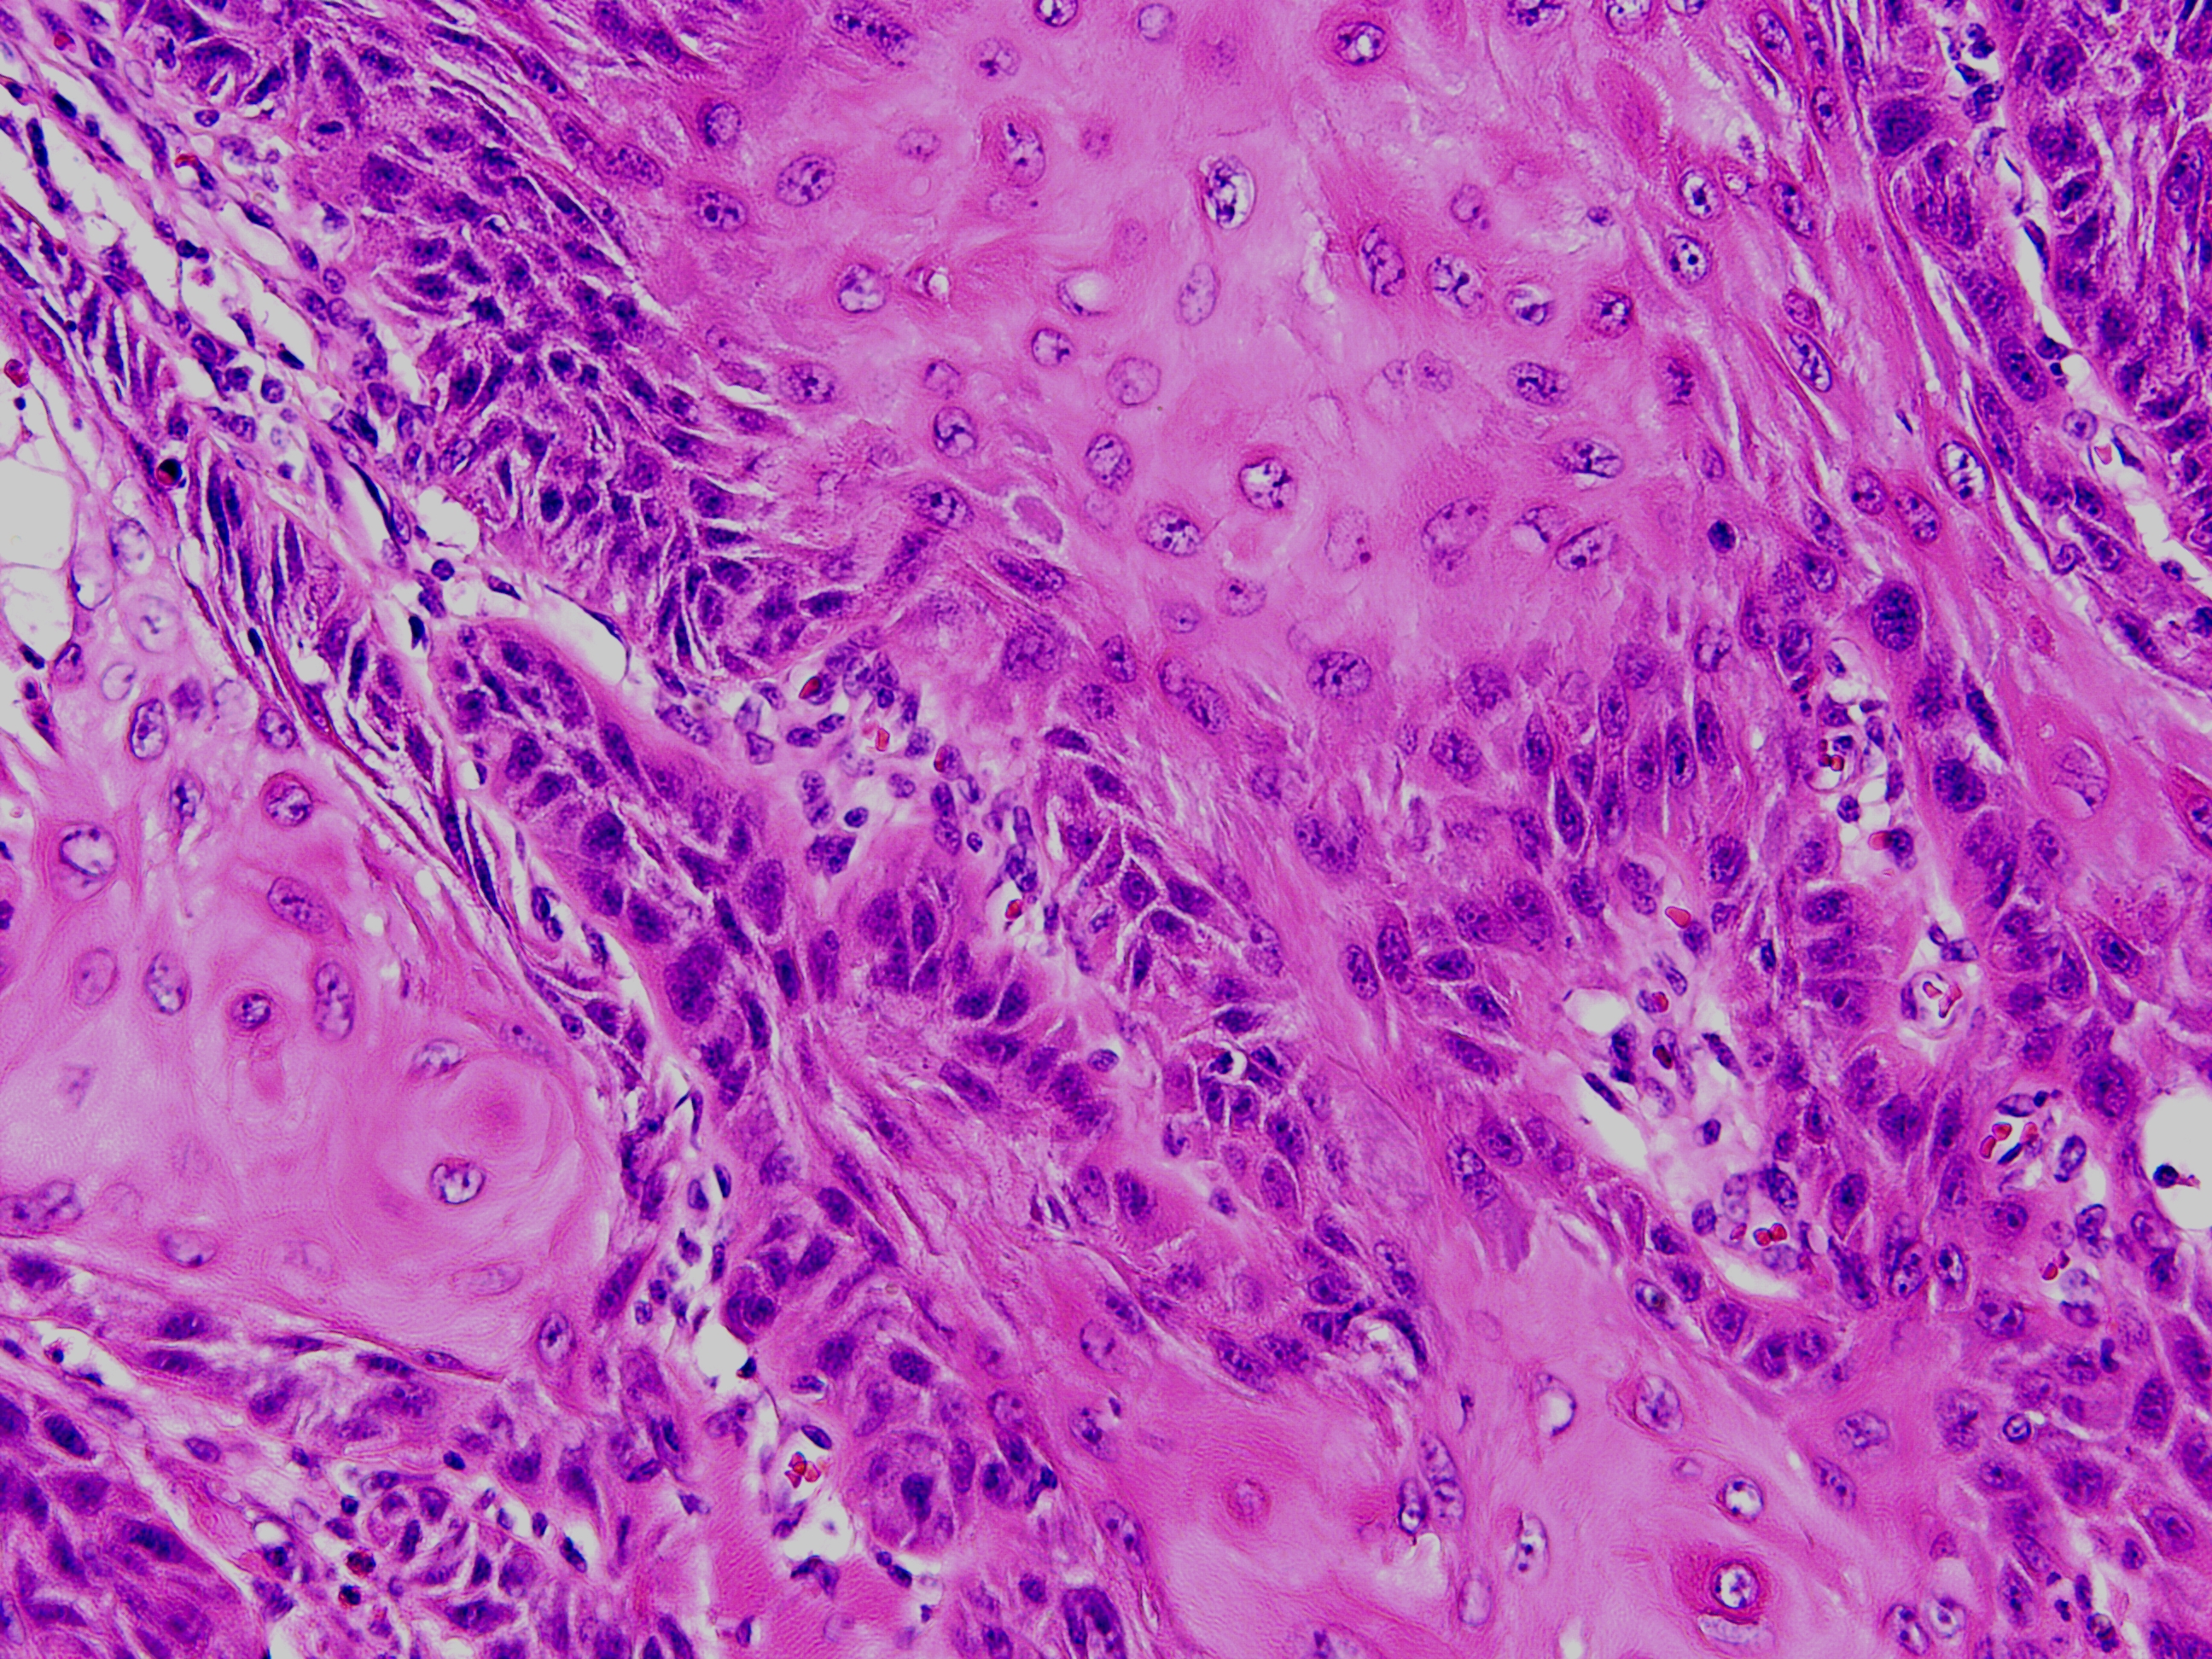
(H&E, original magnification x200)
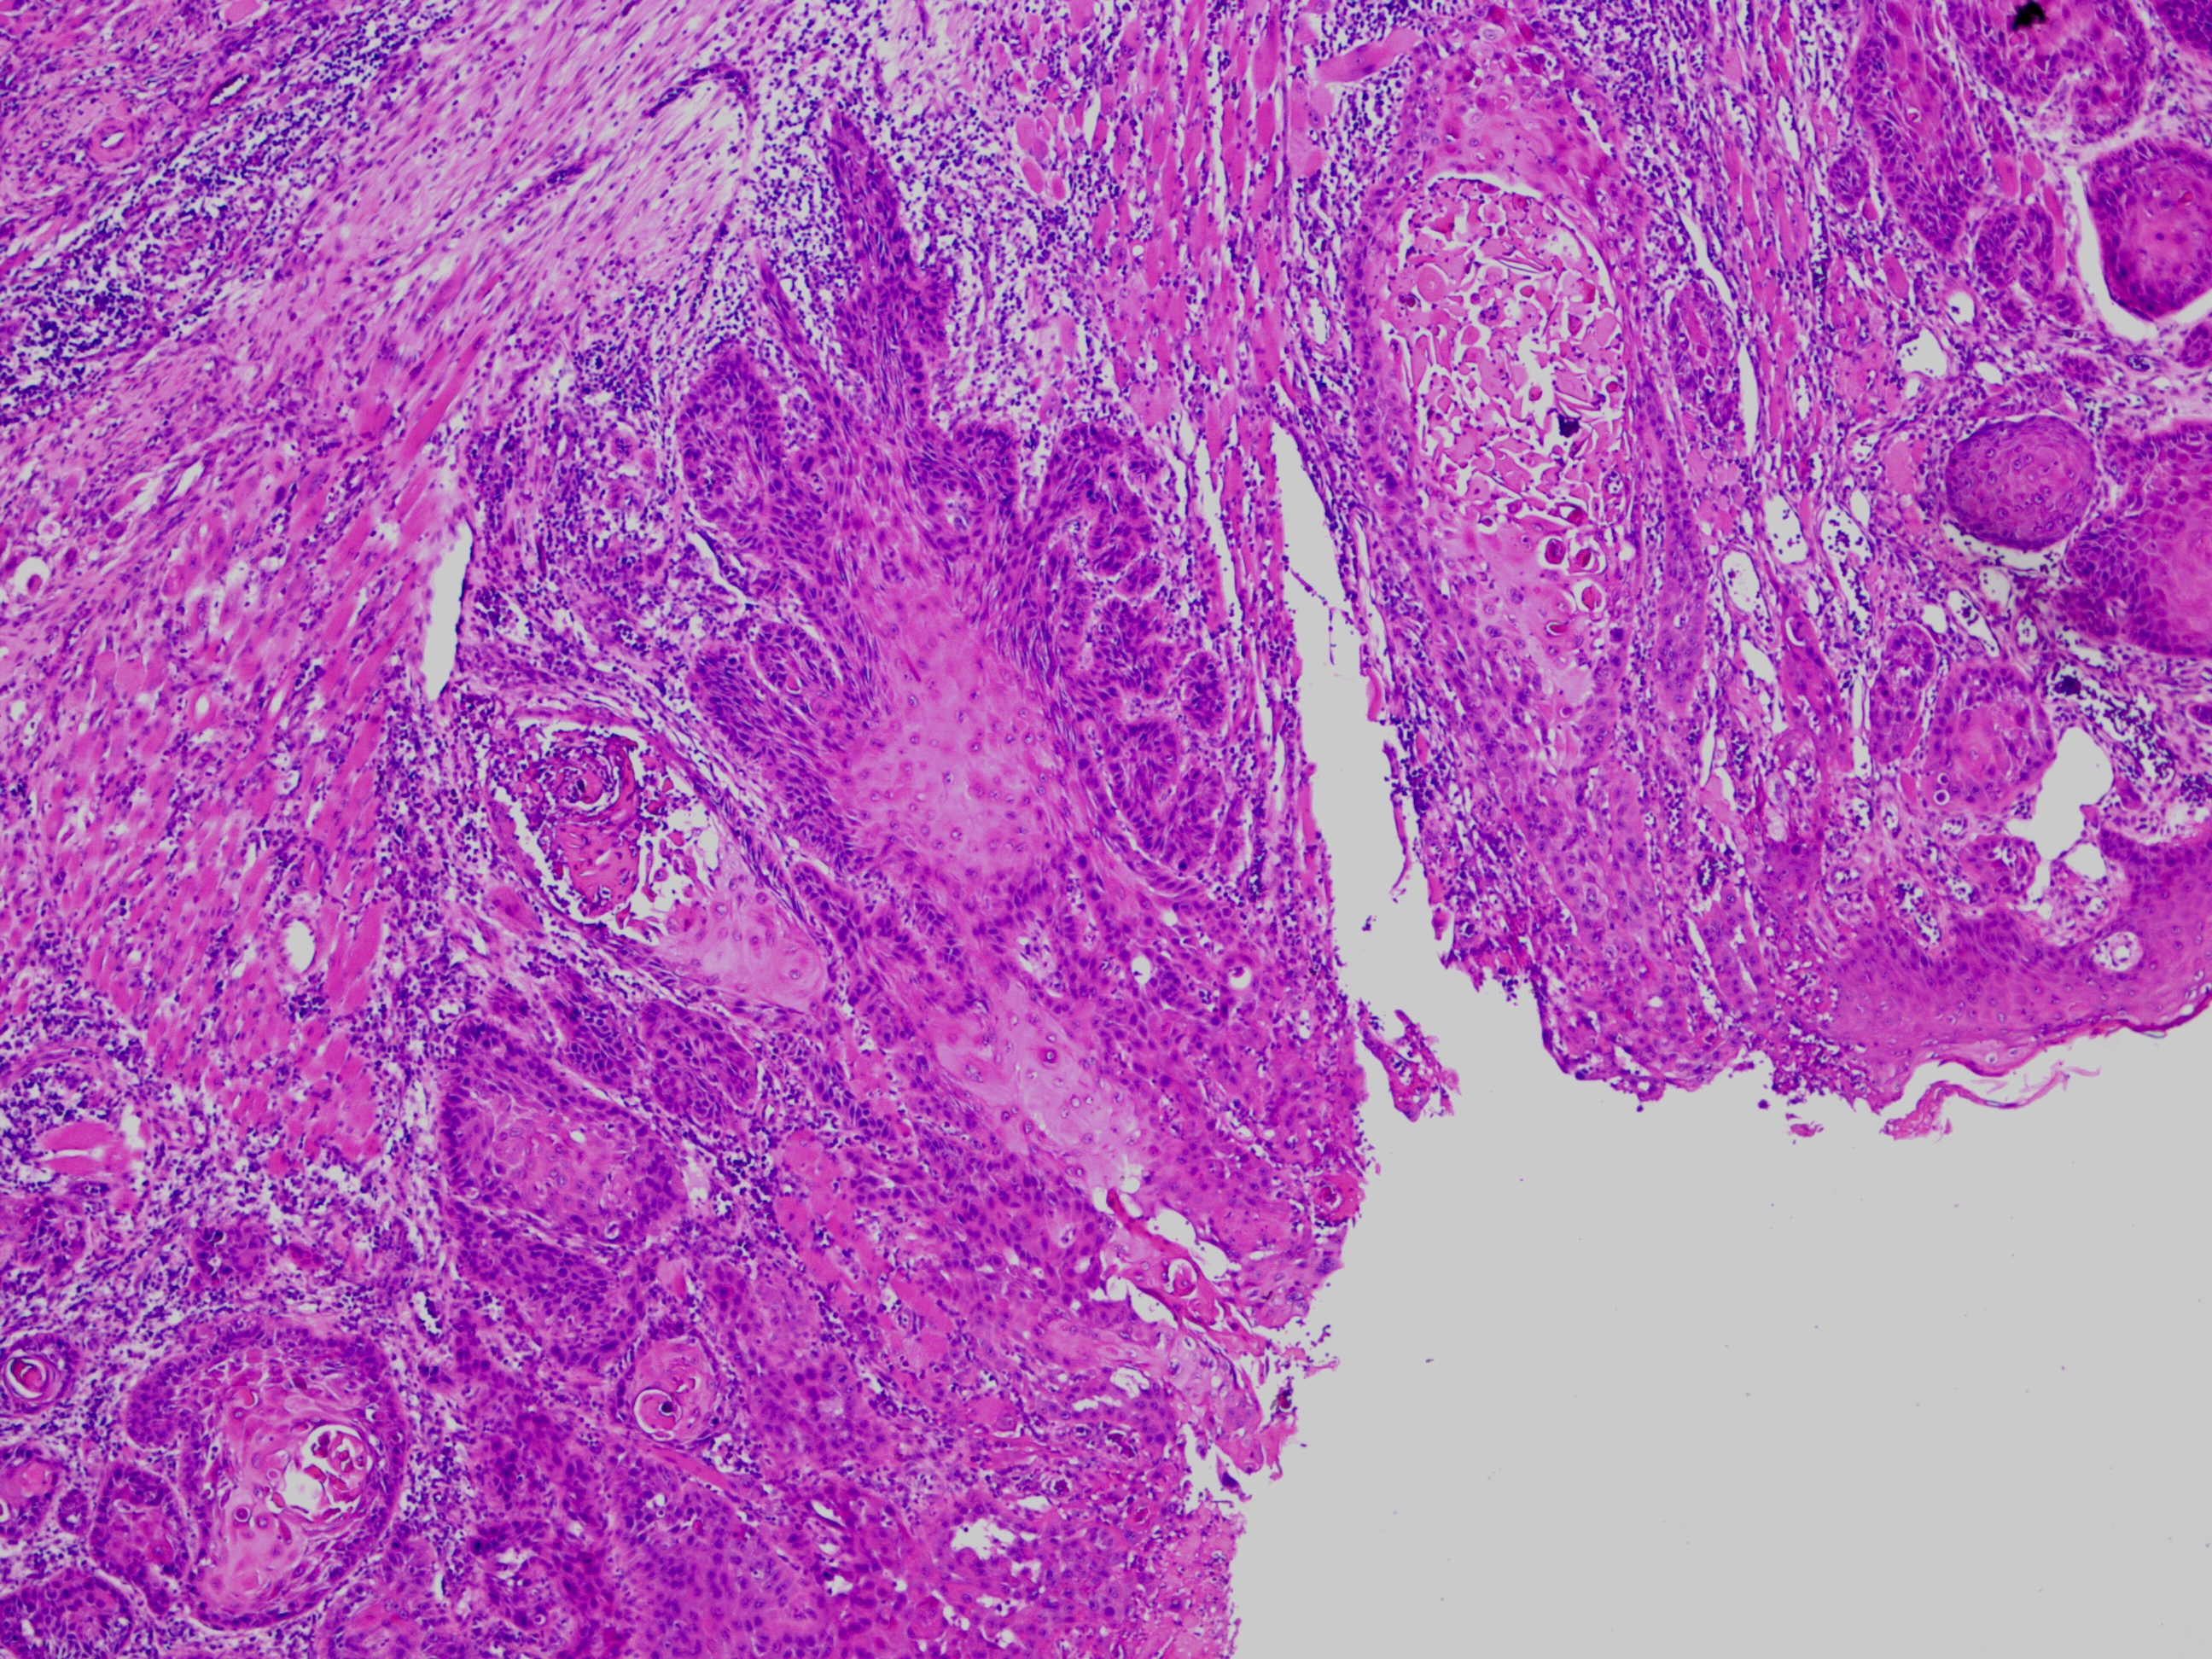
(H&E, original magnification x40)
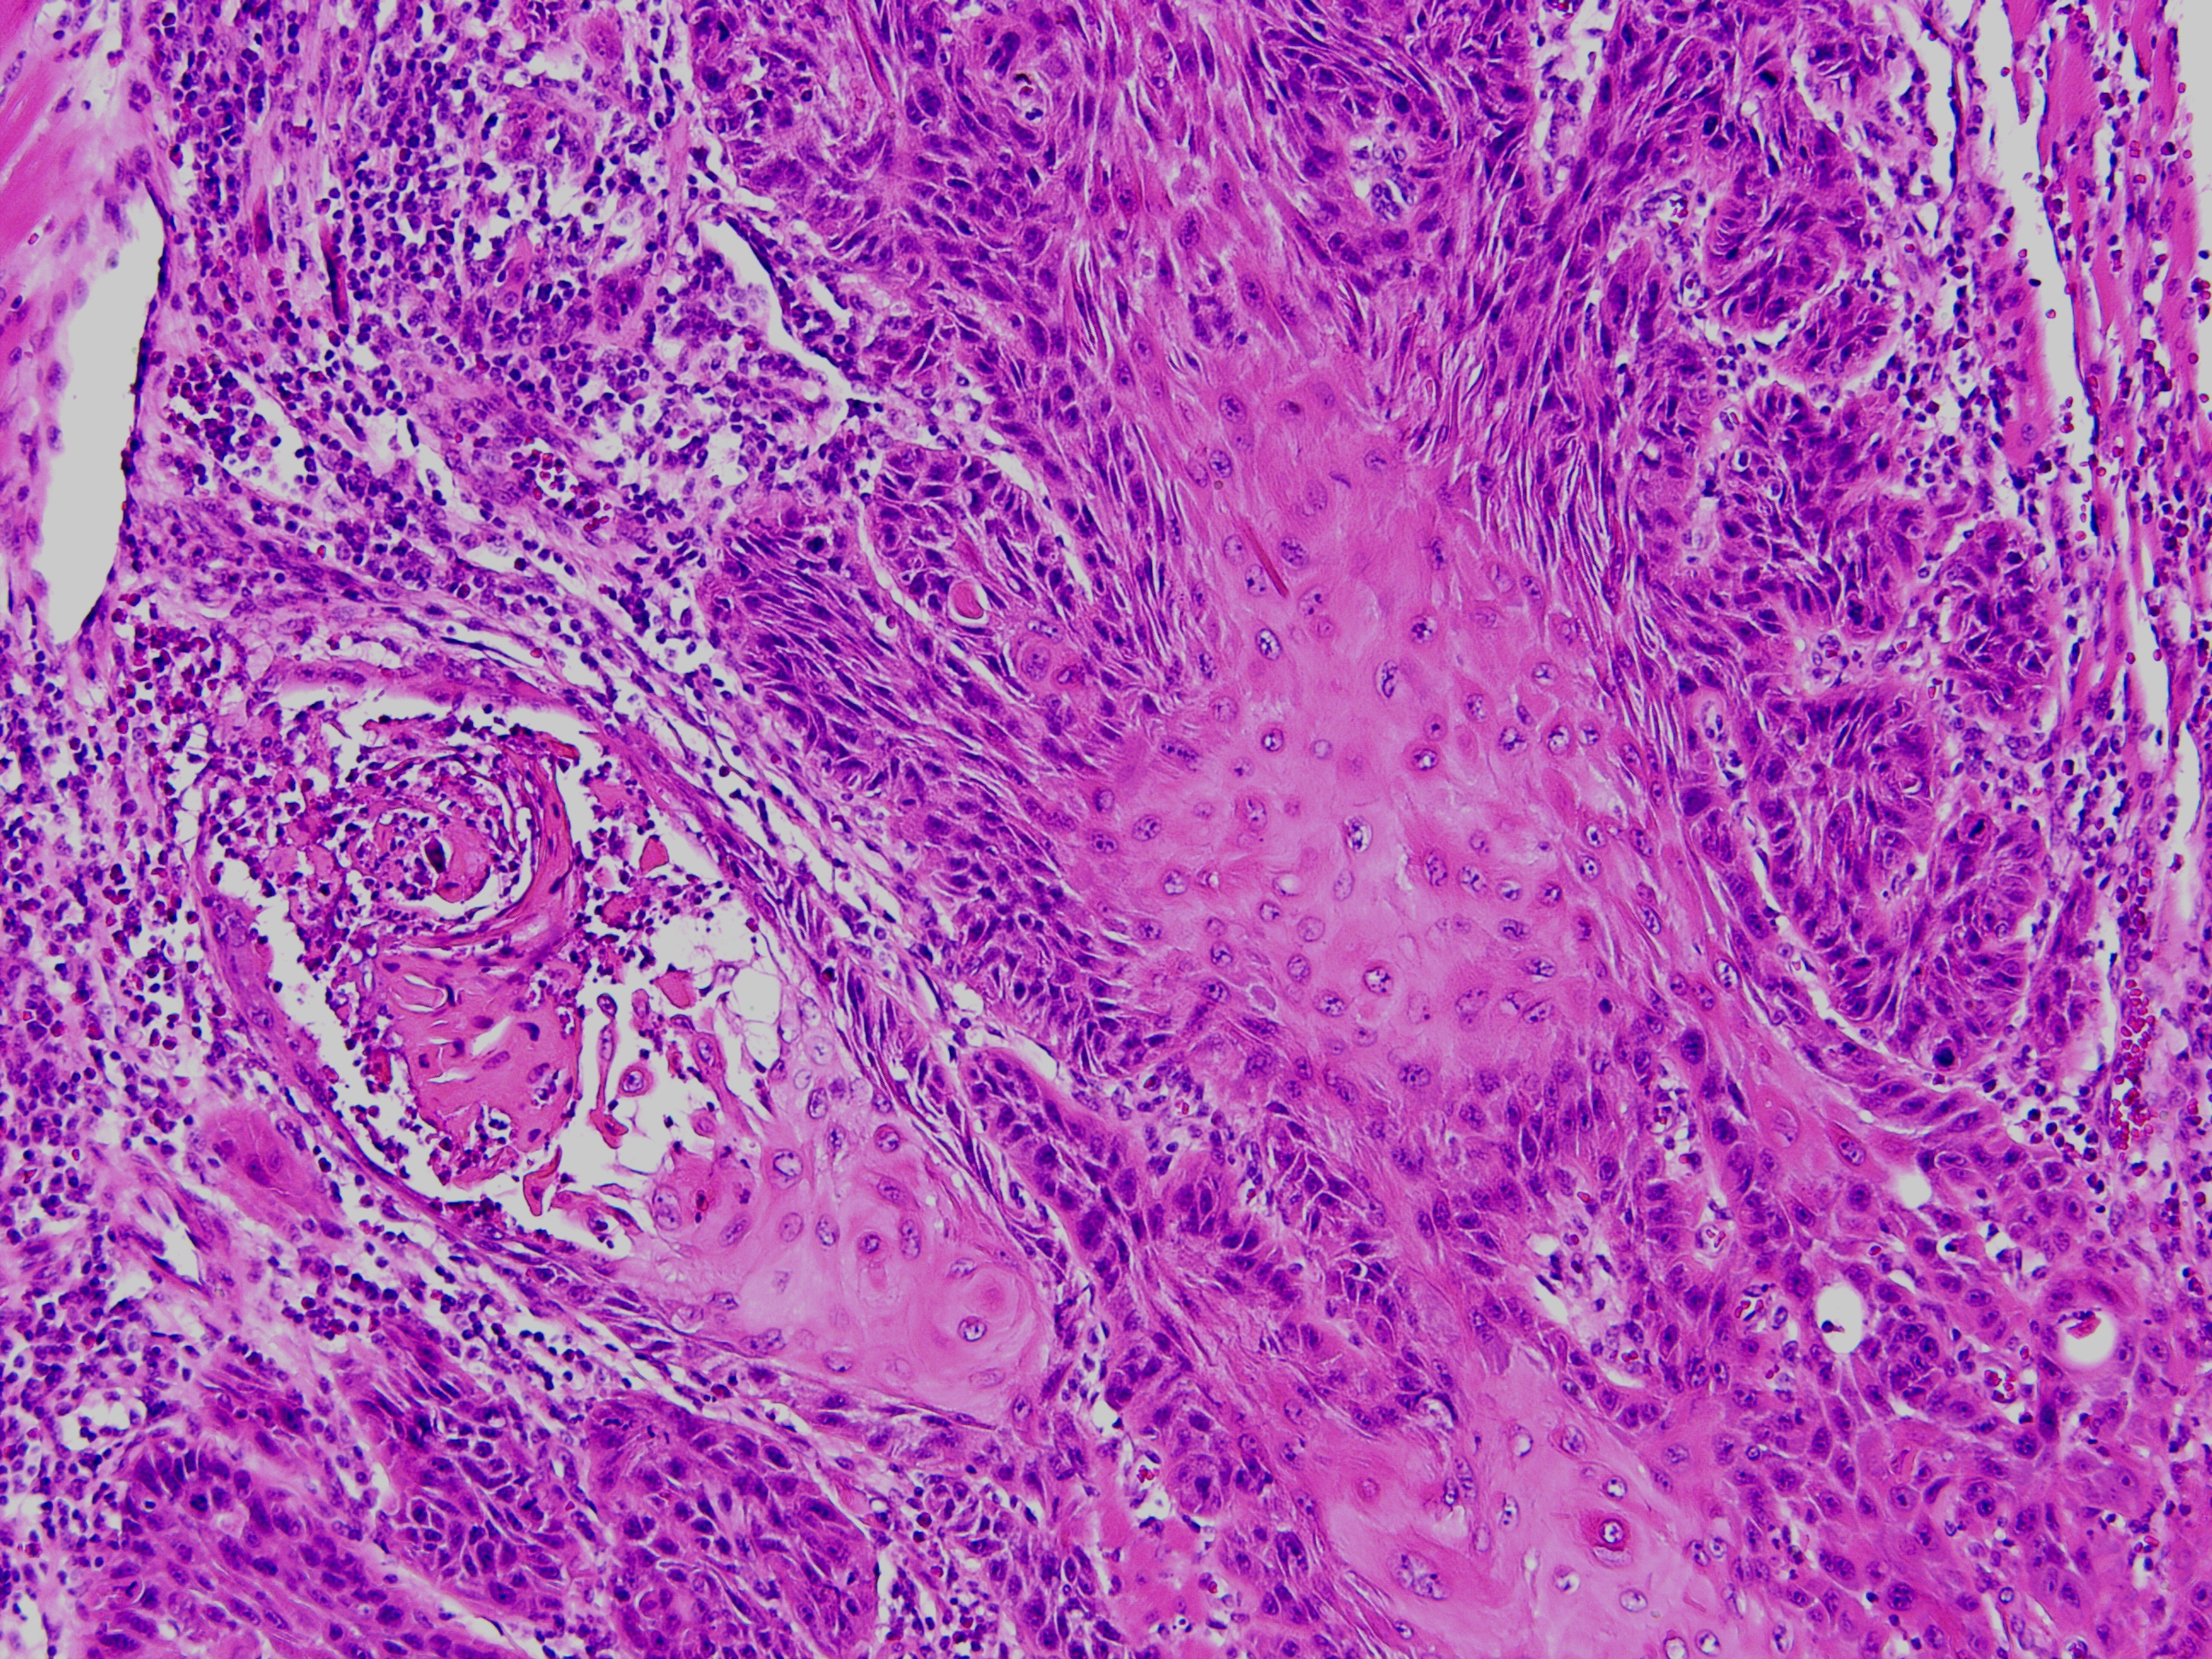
(H&E, original magnification x100)
Paraffin section from the tongue, H&E: three microscope photos from the central part of the tumor.
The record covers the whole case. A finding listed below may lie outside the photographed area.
The tumor was diagnosed as moderately differentiated squamous cell carcinoma of the tongue. The record shows no perineural invasion, vascular invasion or regional lymph node metastasis. The record gives the resection margin as negative.